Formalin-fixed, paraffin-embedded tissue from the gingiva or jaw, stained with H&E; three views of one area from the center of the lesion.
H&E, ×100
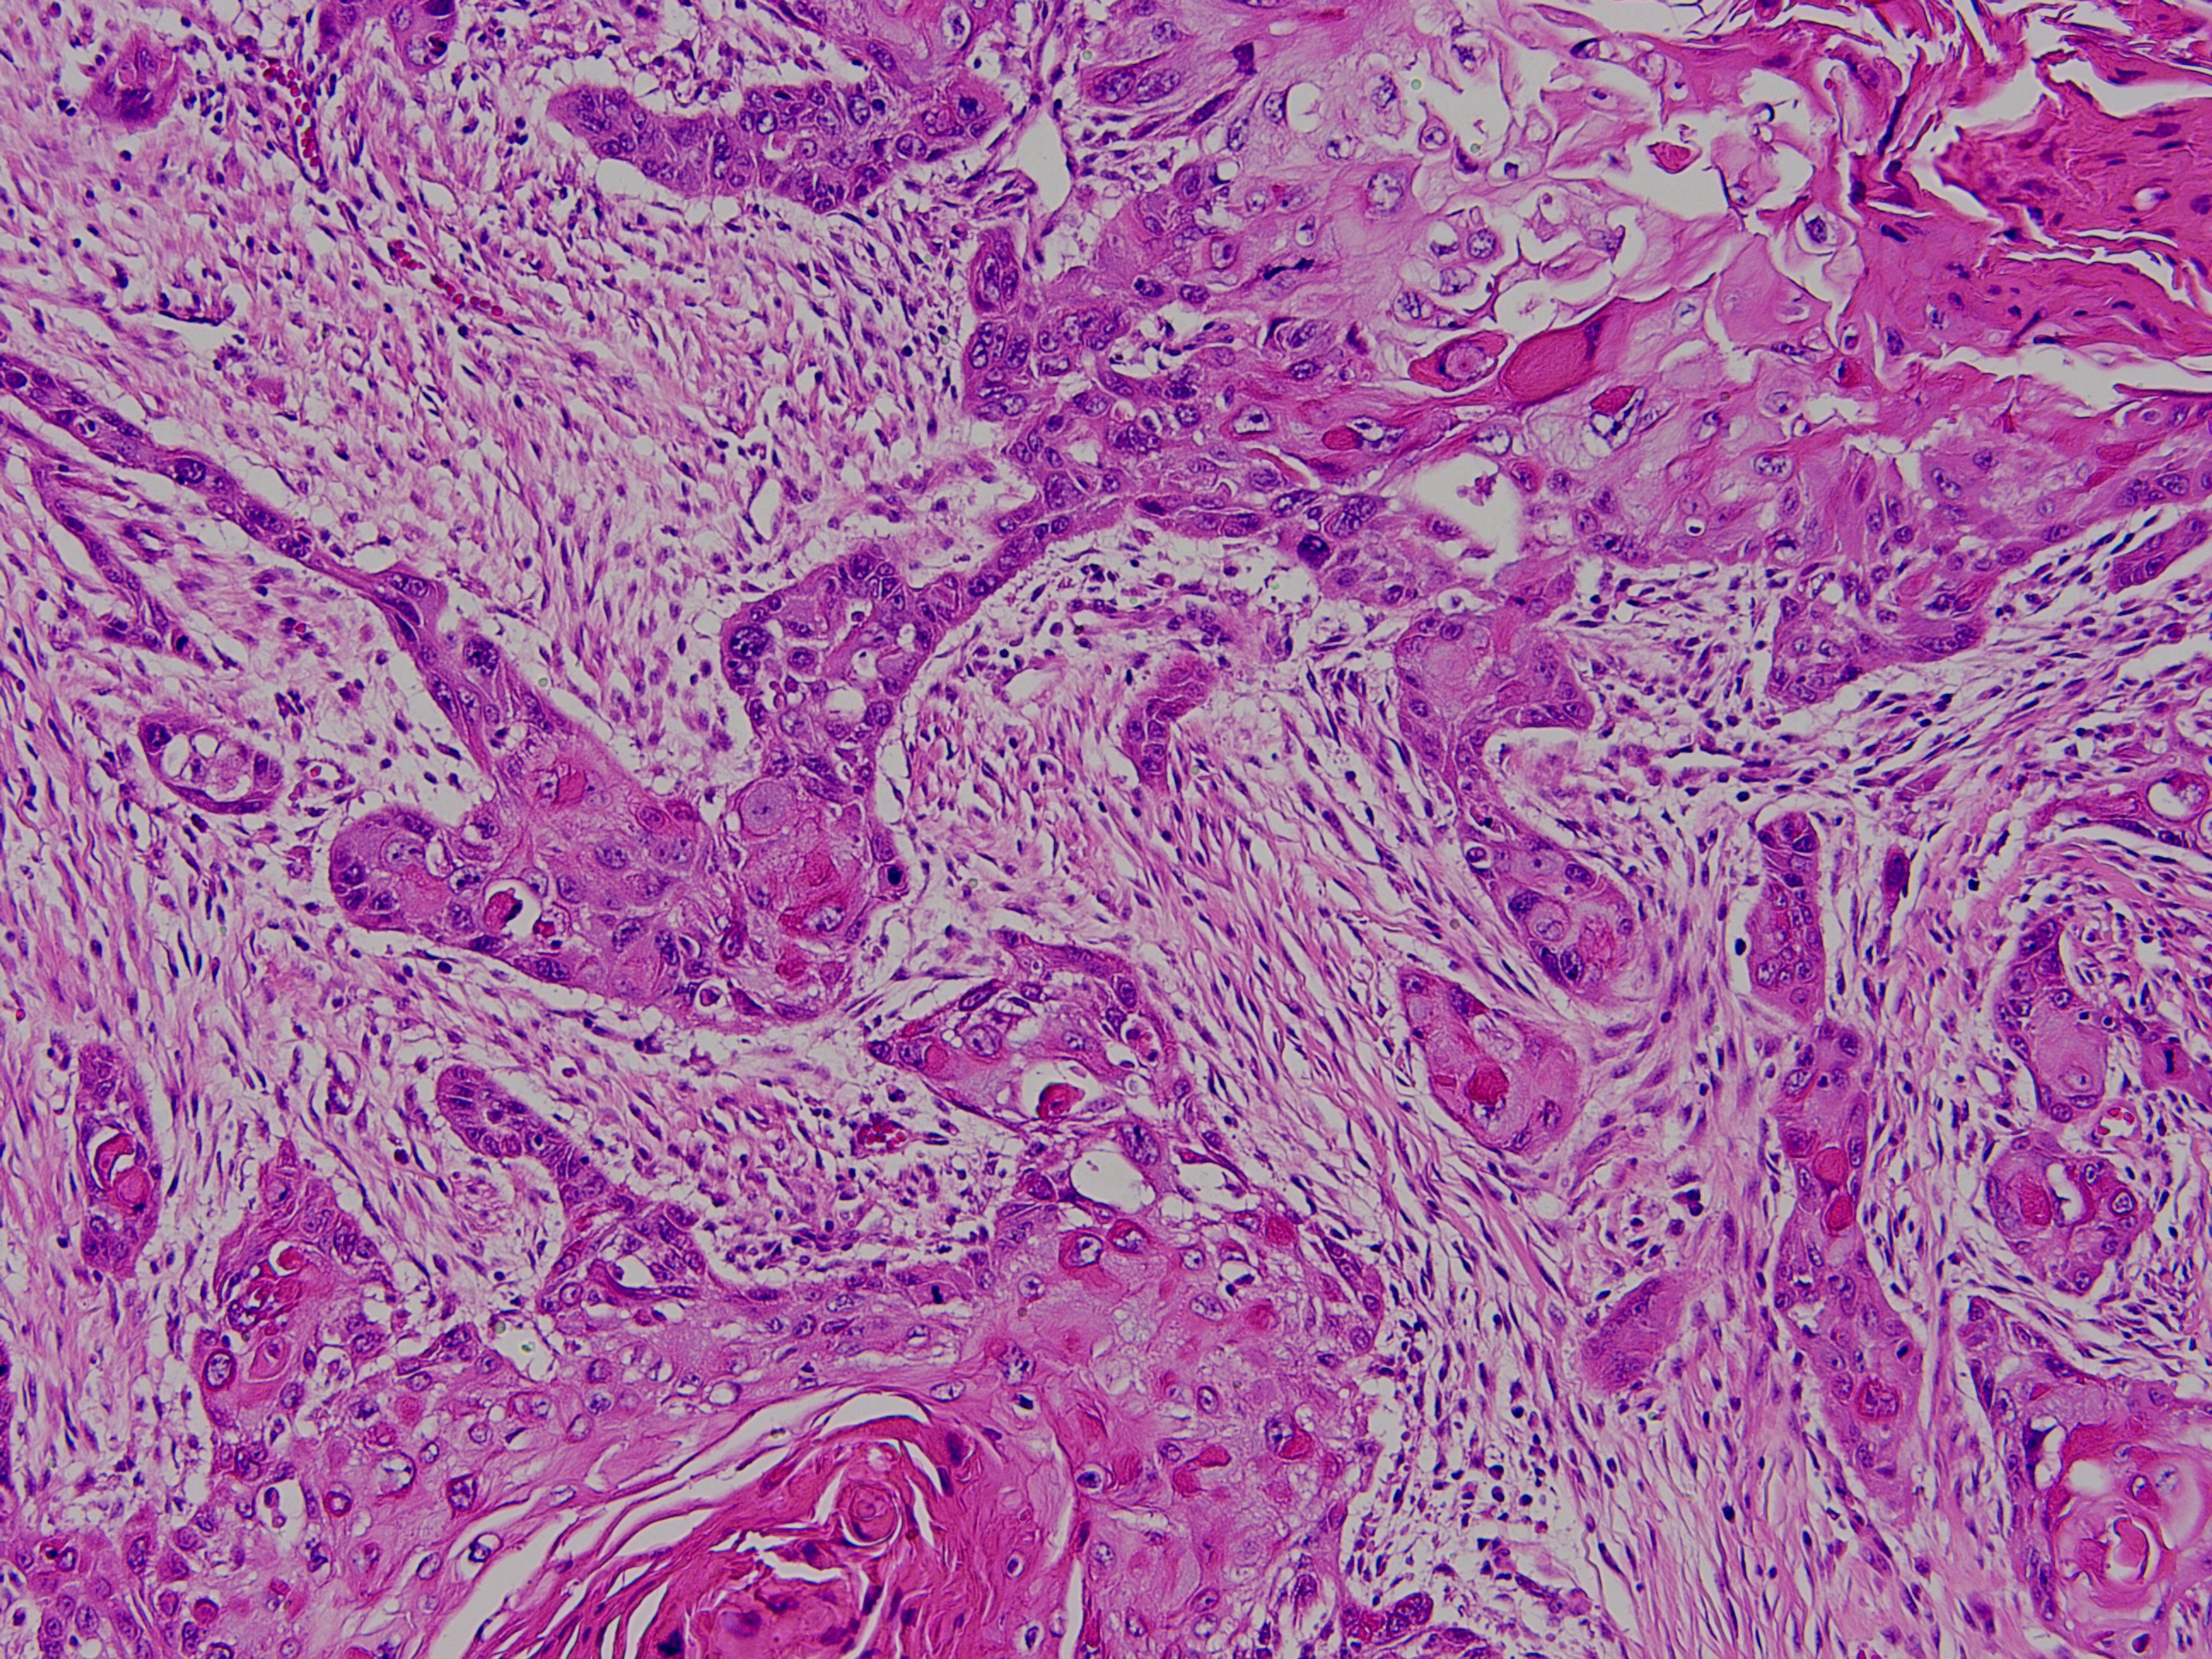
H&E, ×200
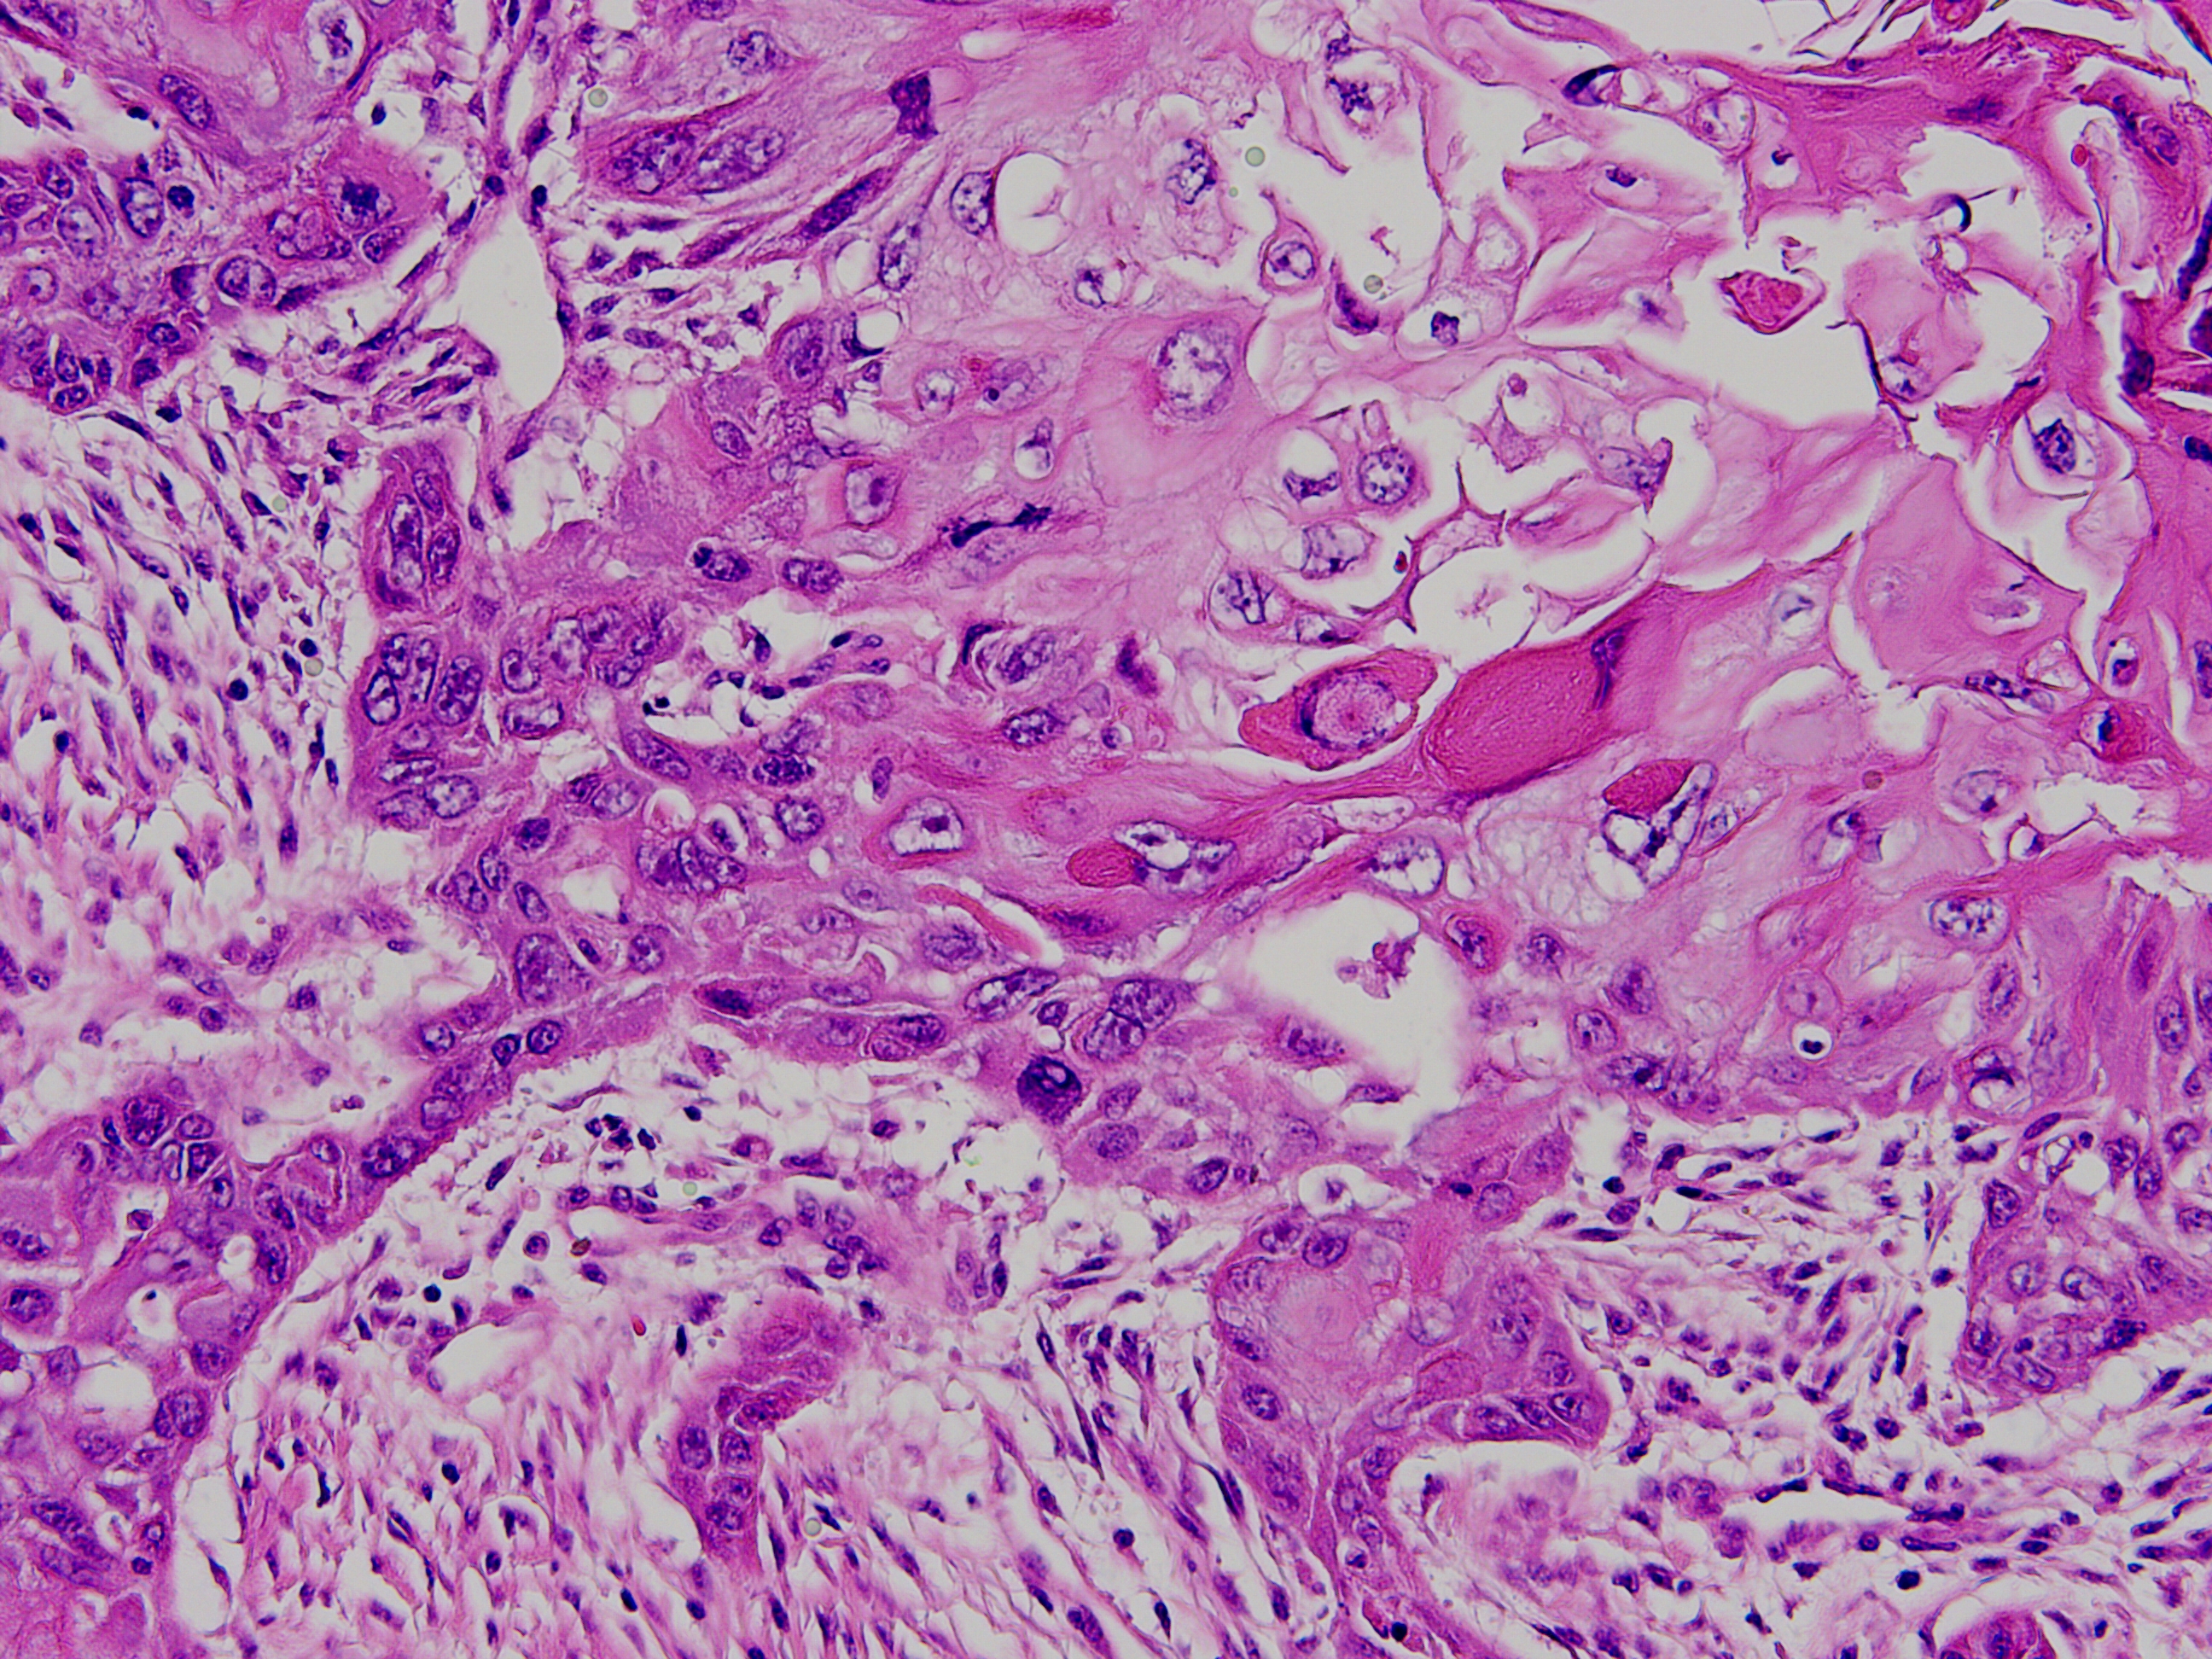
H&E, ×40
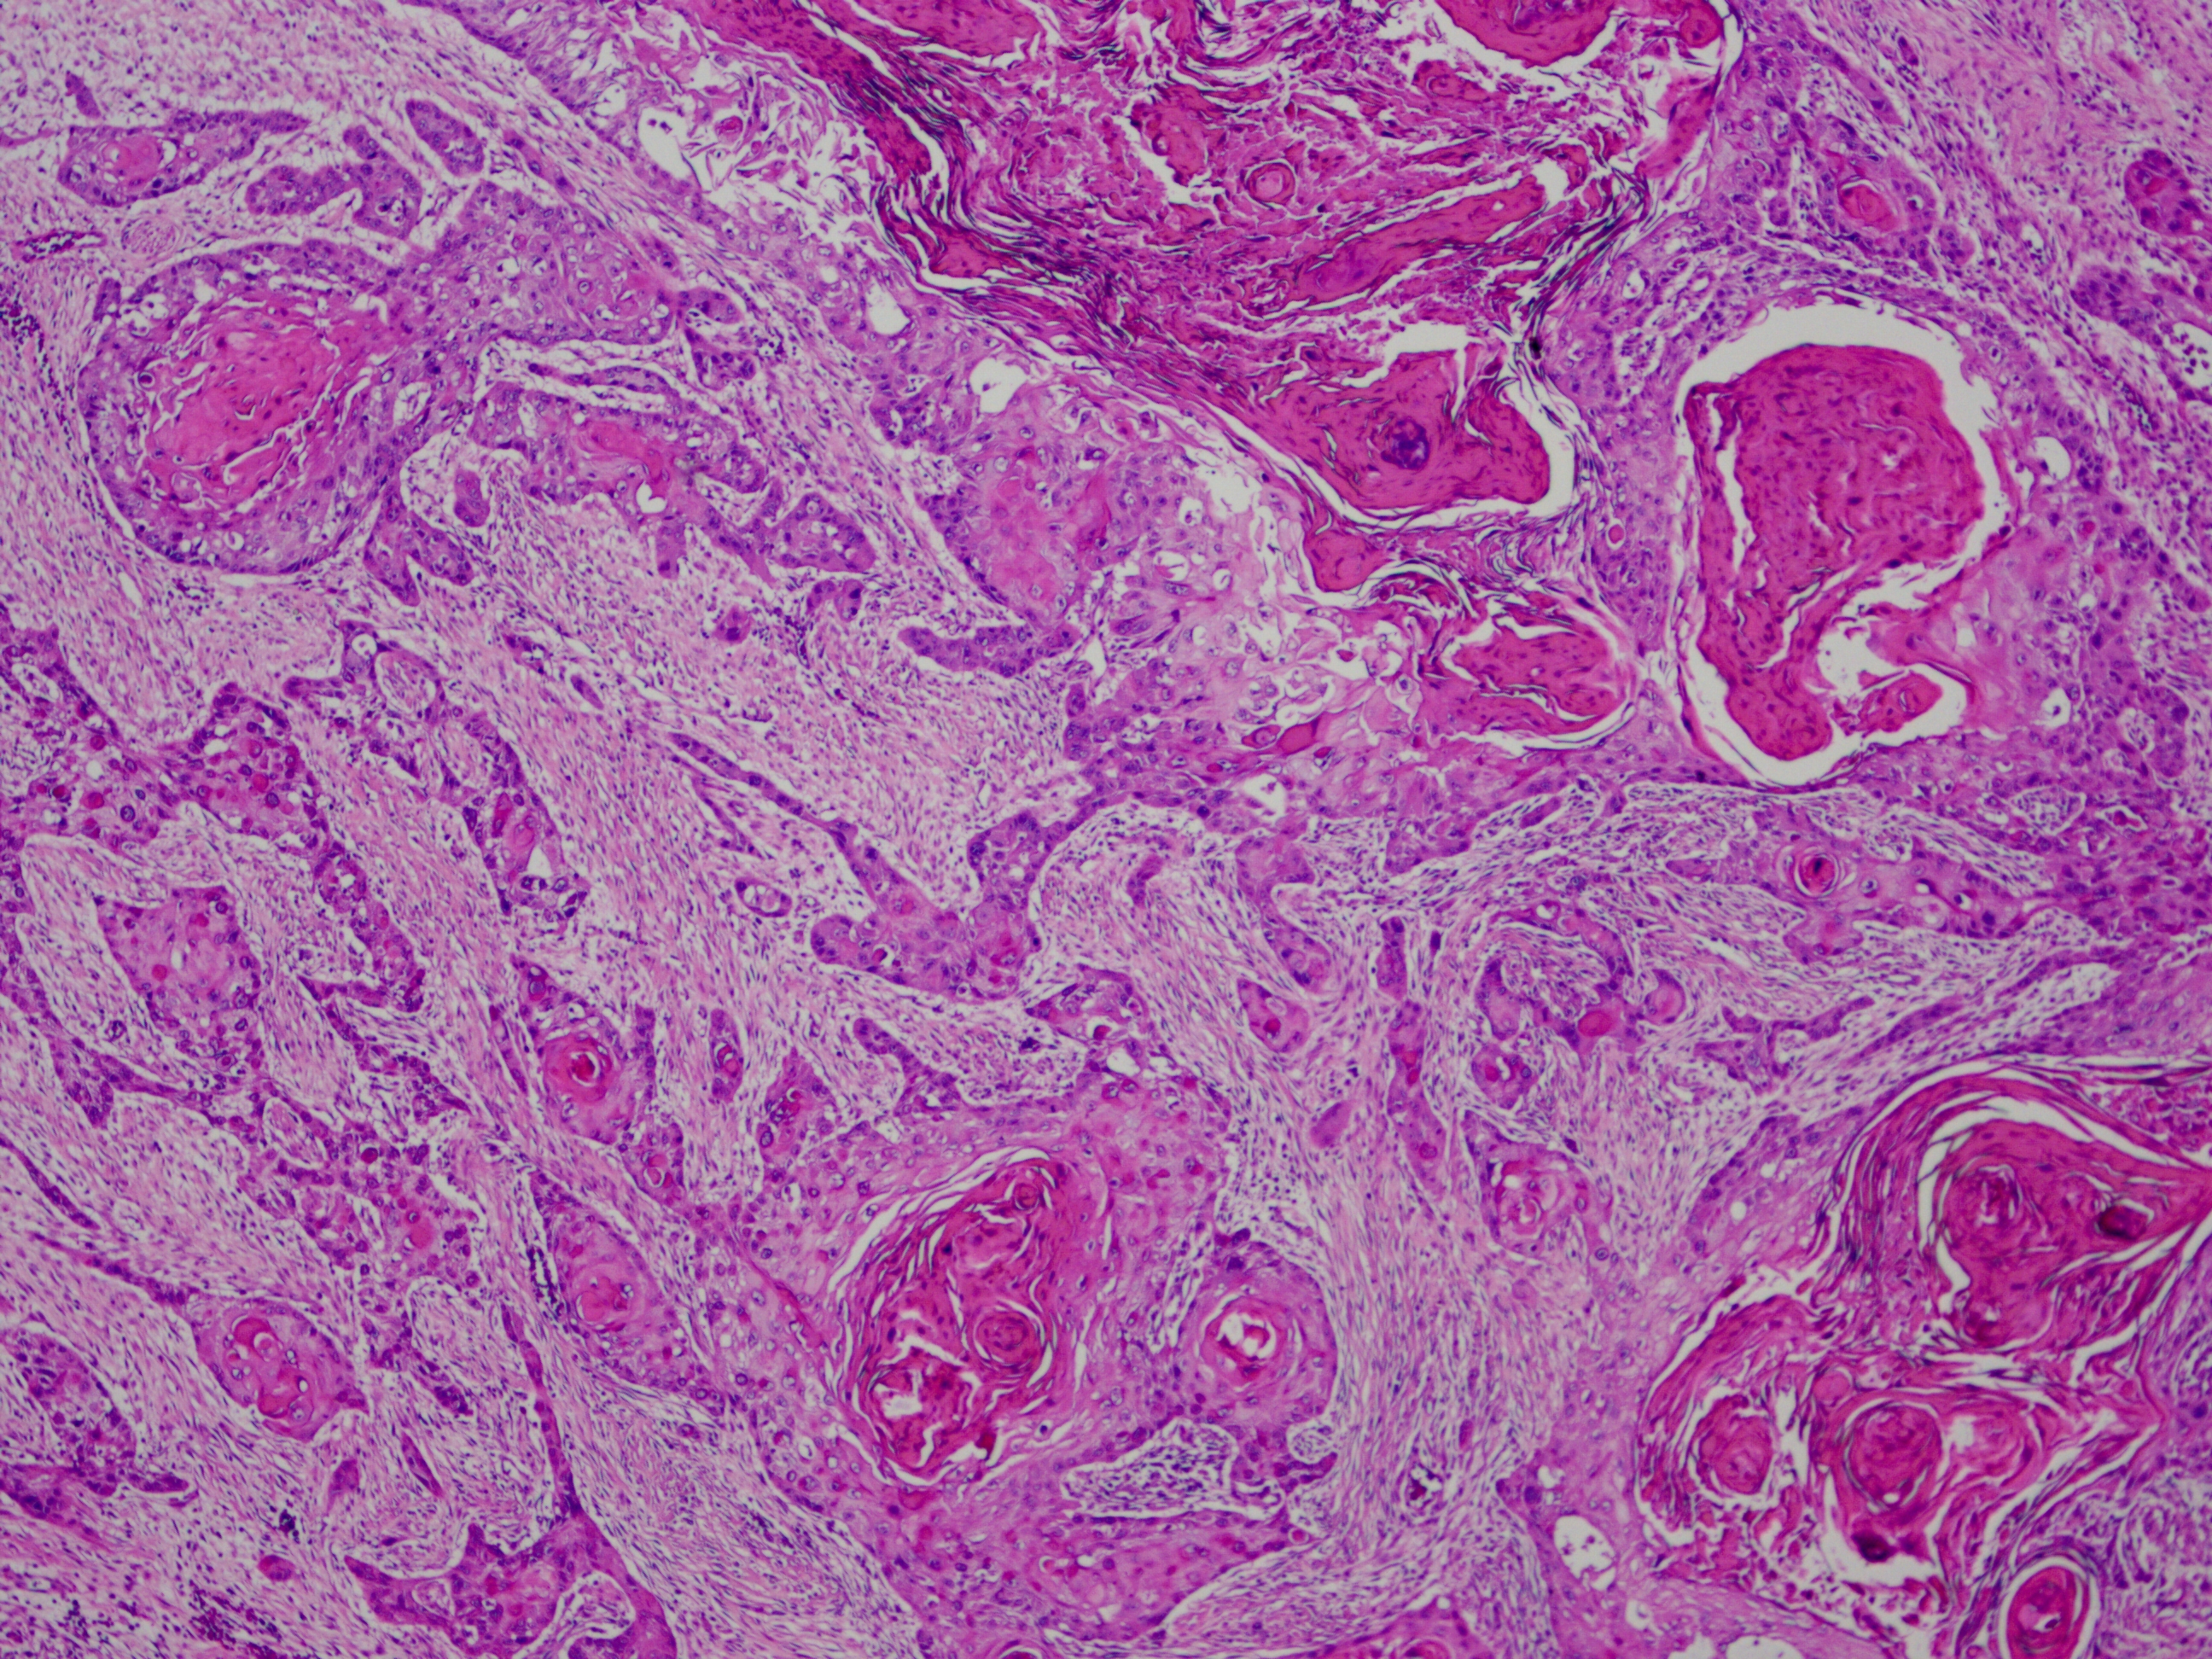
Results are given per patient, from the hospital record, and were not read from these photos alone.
{"diagnosis": "squamous cell carcinoma", "differentiation": "poorly differentiated", "recorded_in_chart": {"perineural_invasion": true, "vascular_invasion": false, "lymph_node_metastasis": true, "surgical_margin": "negative"}}